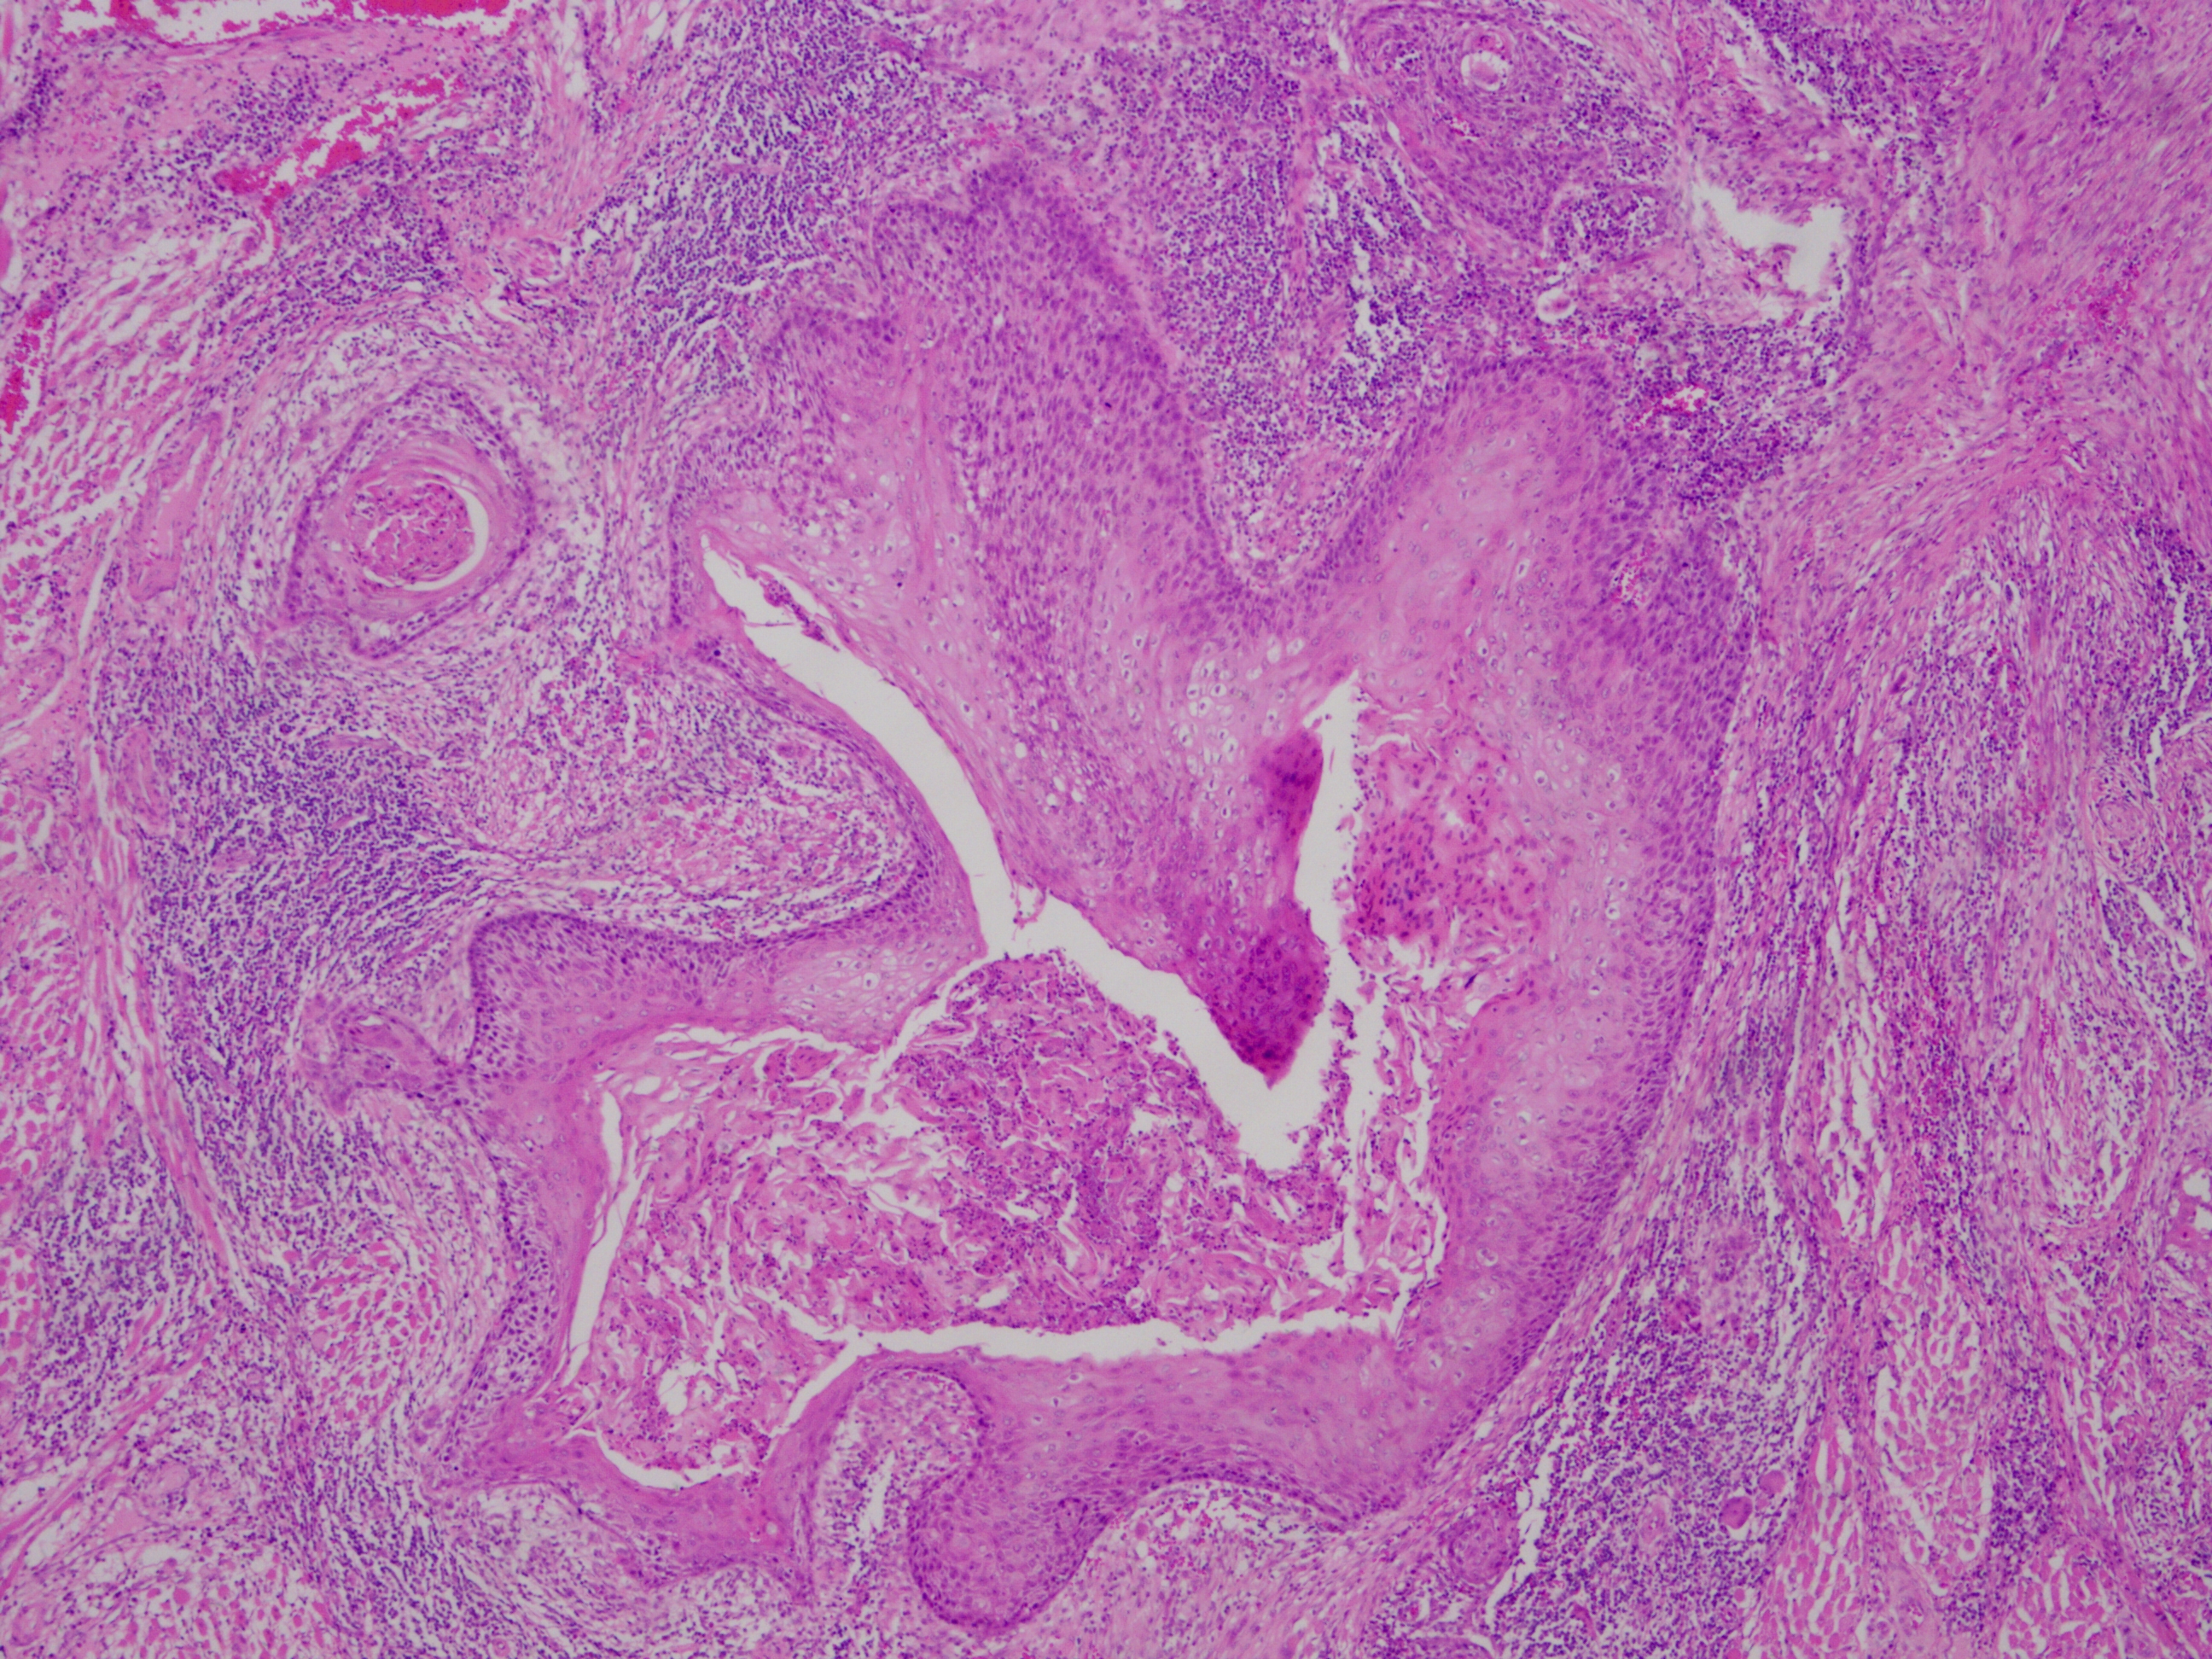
(H&E, ×40)
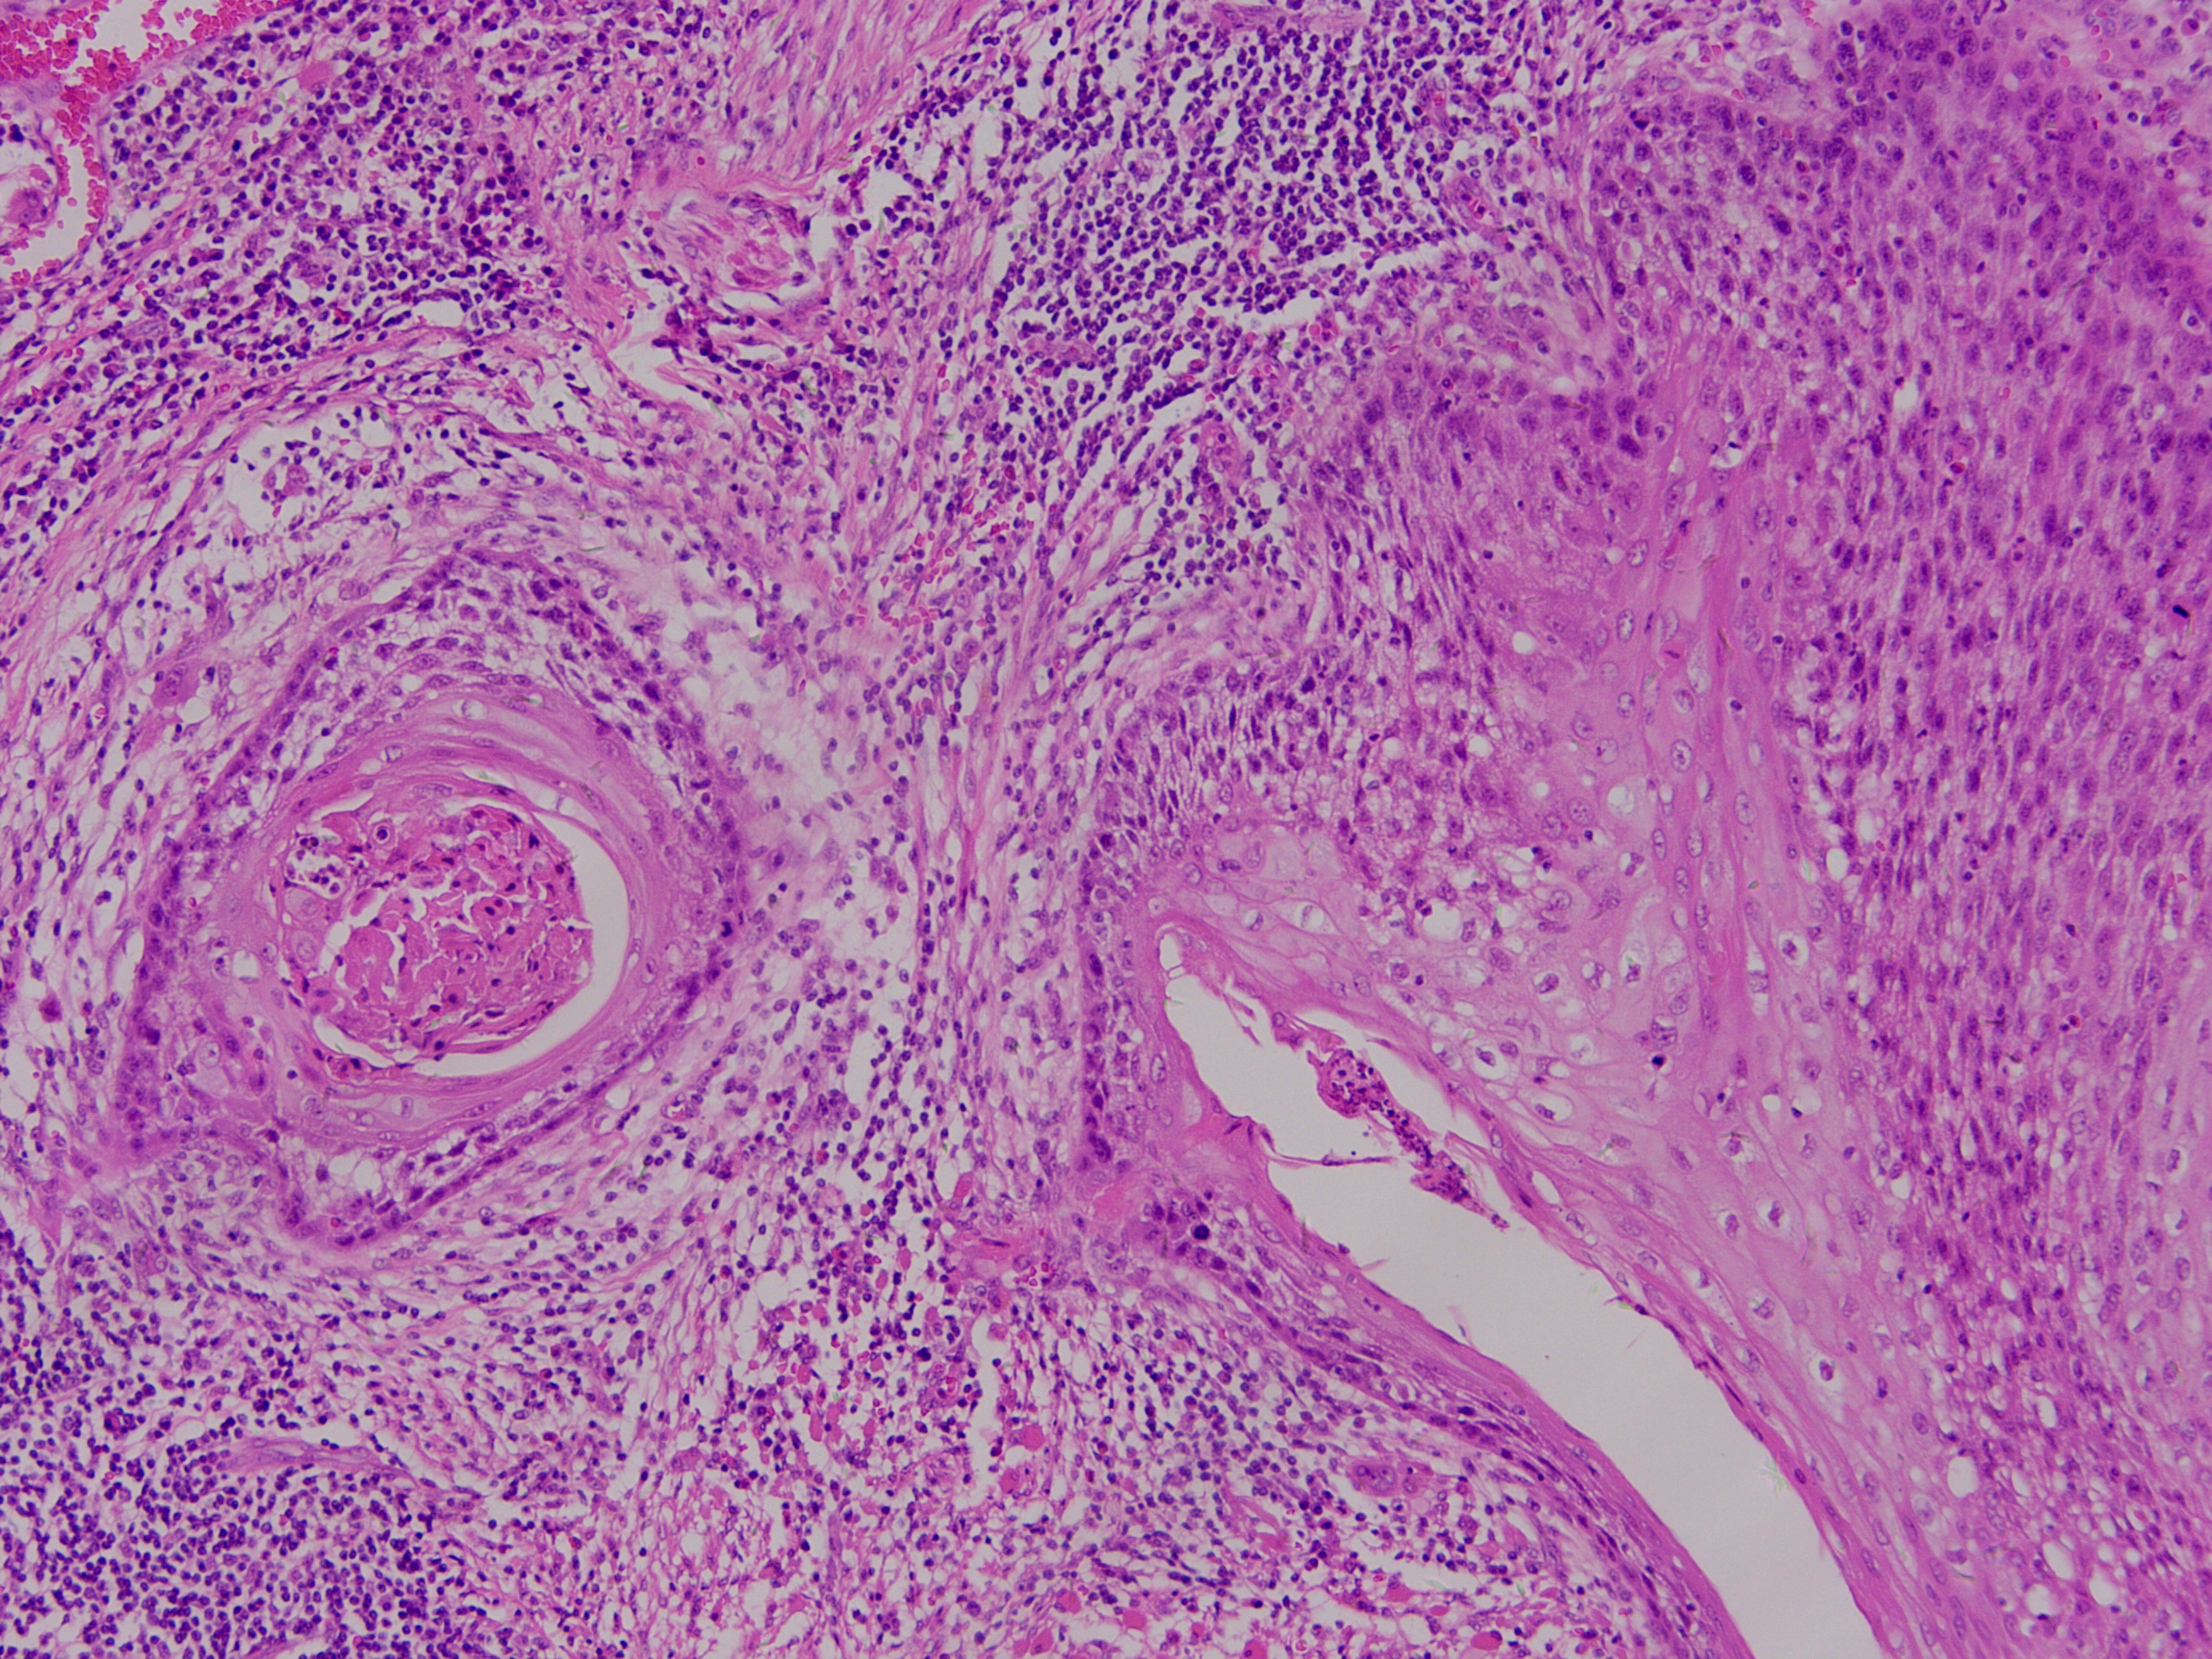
(H&E, ×100)
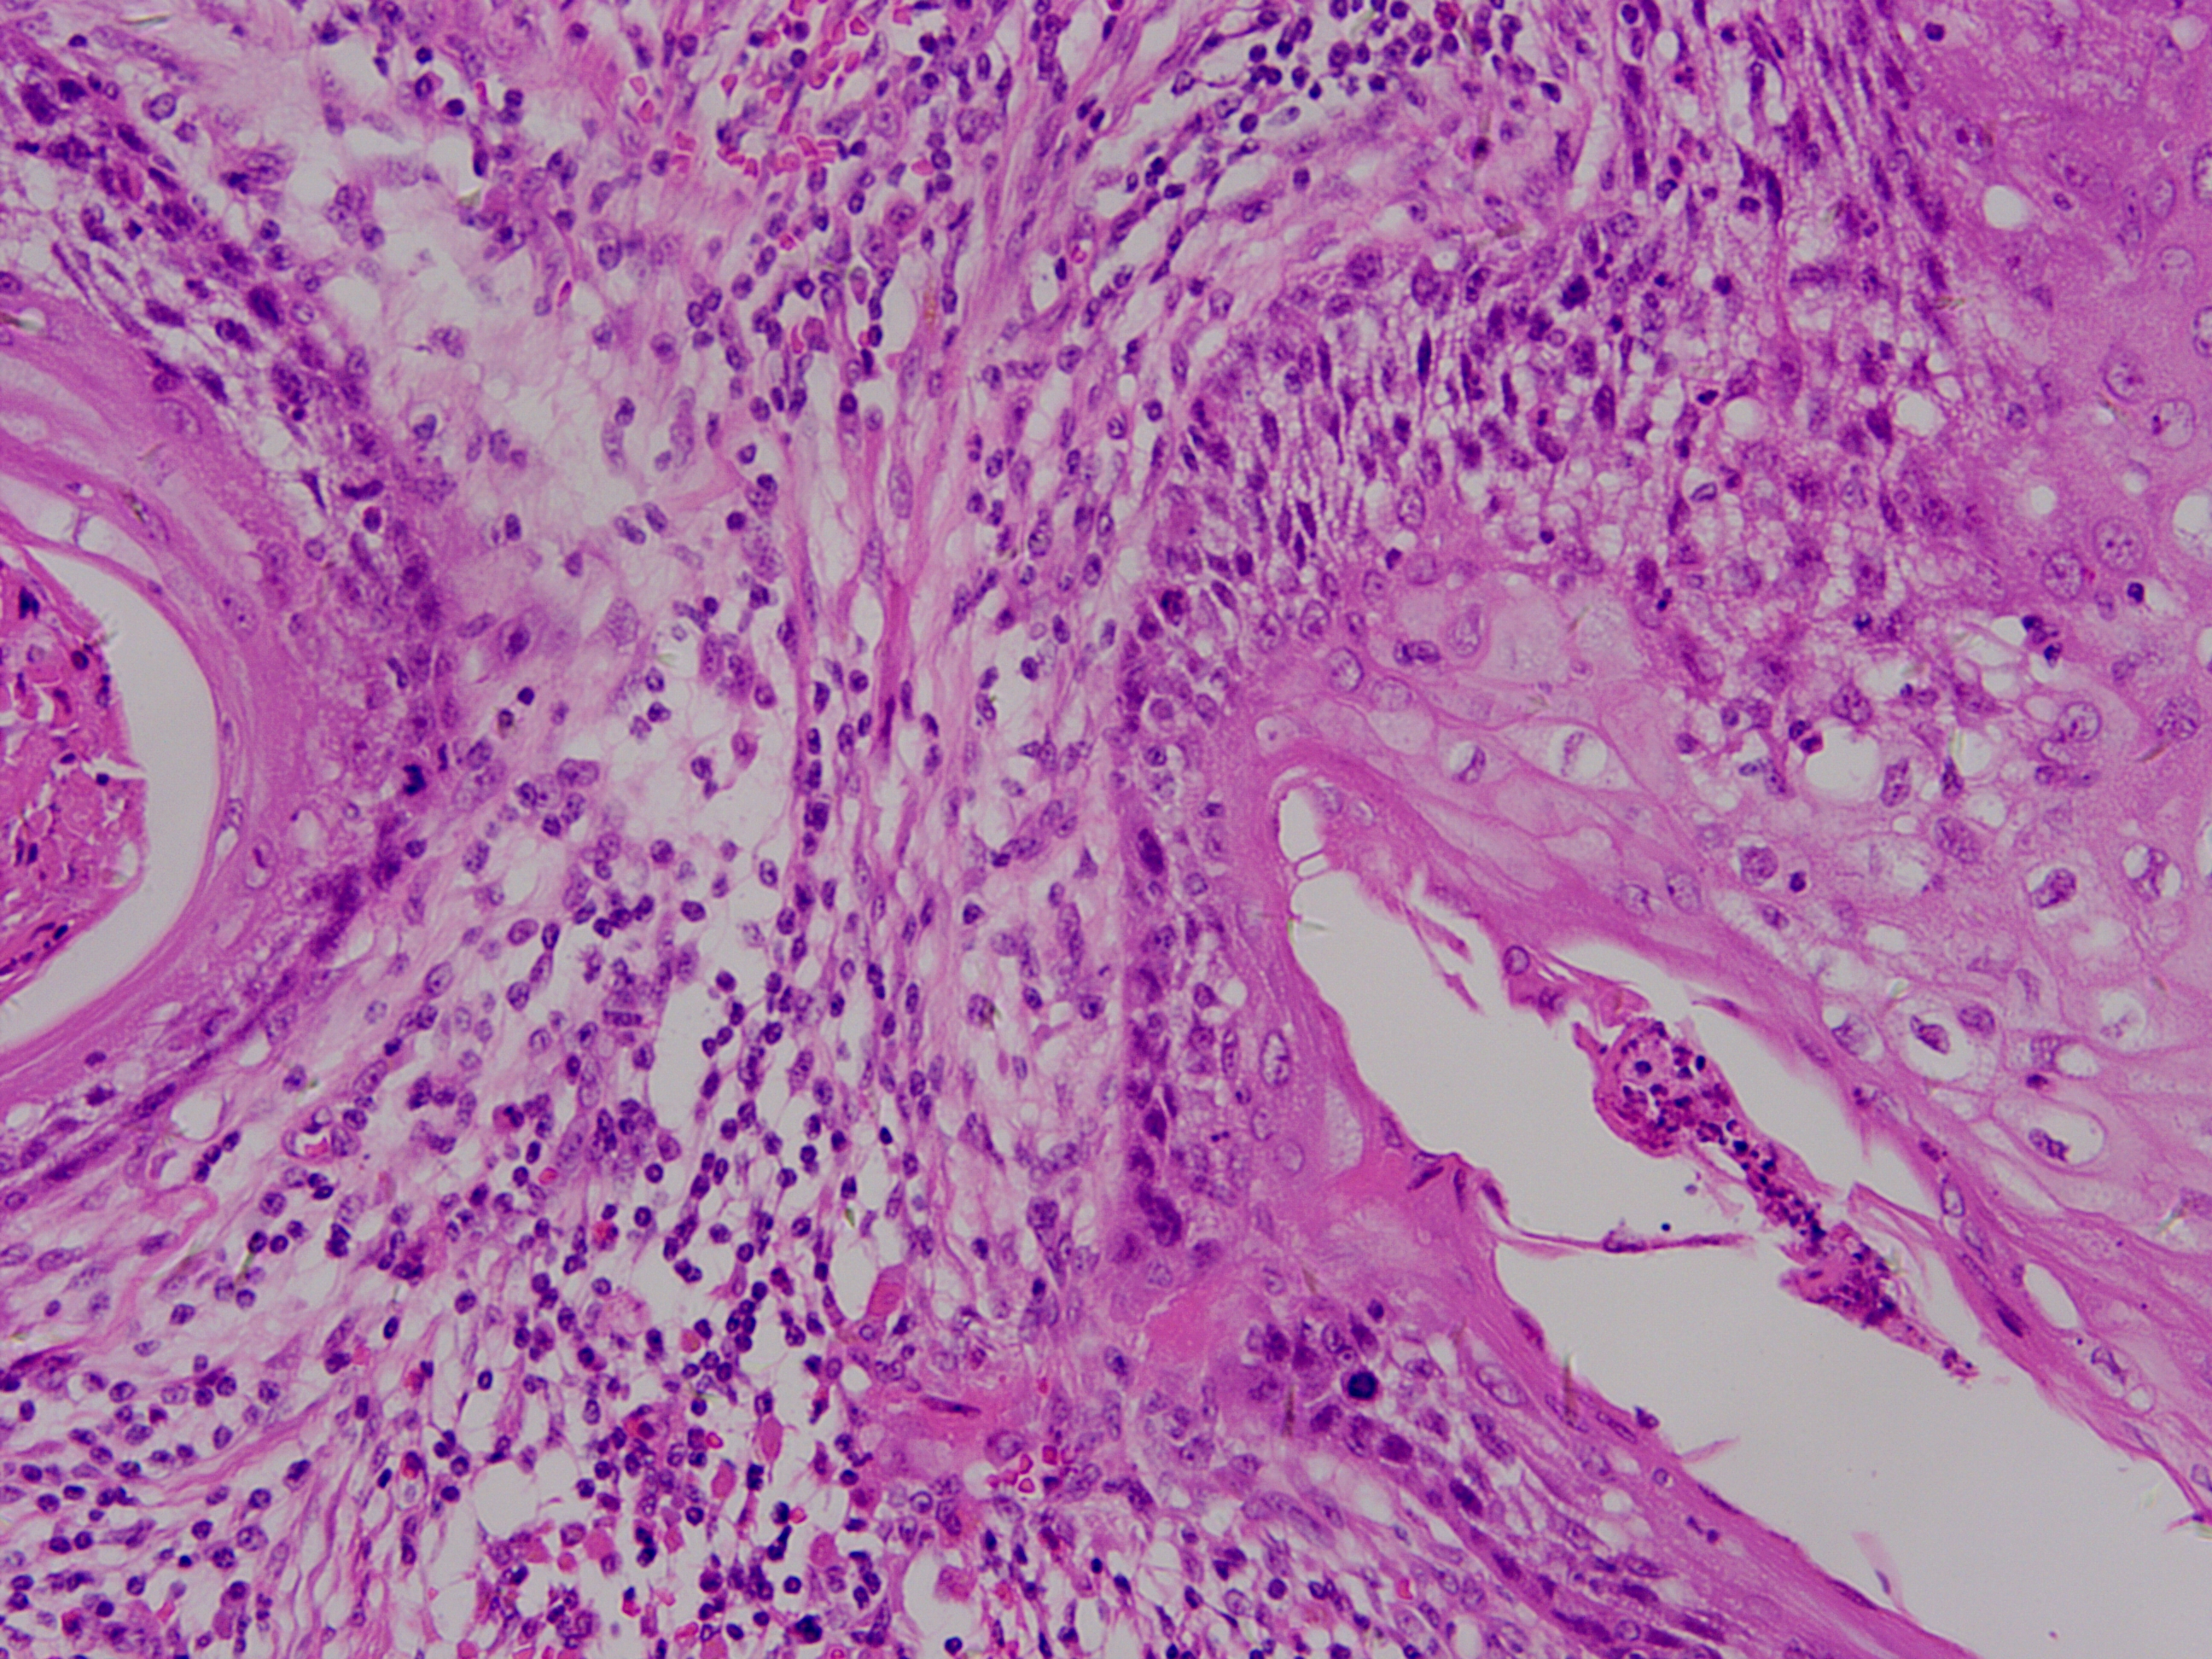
(H&E, ×200)
Histology of a lesion of the tongue (H&E). The pathologist photographed the core of the tumor.
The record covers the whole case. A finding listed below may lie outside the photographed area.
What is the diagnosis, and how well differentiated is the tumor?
Moderately differentiated squamous cell carcinoma (G2).
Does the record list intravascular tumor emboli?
No, none was recorded.
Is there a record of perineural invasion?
Yes, this was recorded.
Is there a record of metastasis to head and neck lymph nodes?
No.
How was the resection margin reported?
Negative.